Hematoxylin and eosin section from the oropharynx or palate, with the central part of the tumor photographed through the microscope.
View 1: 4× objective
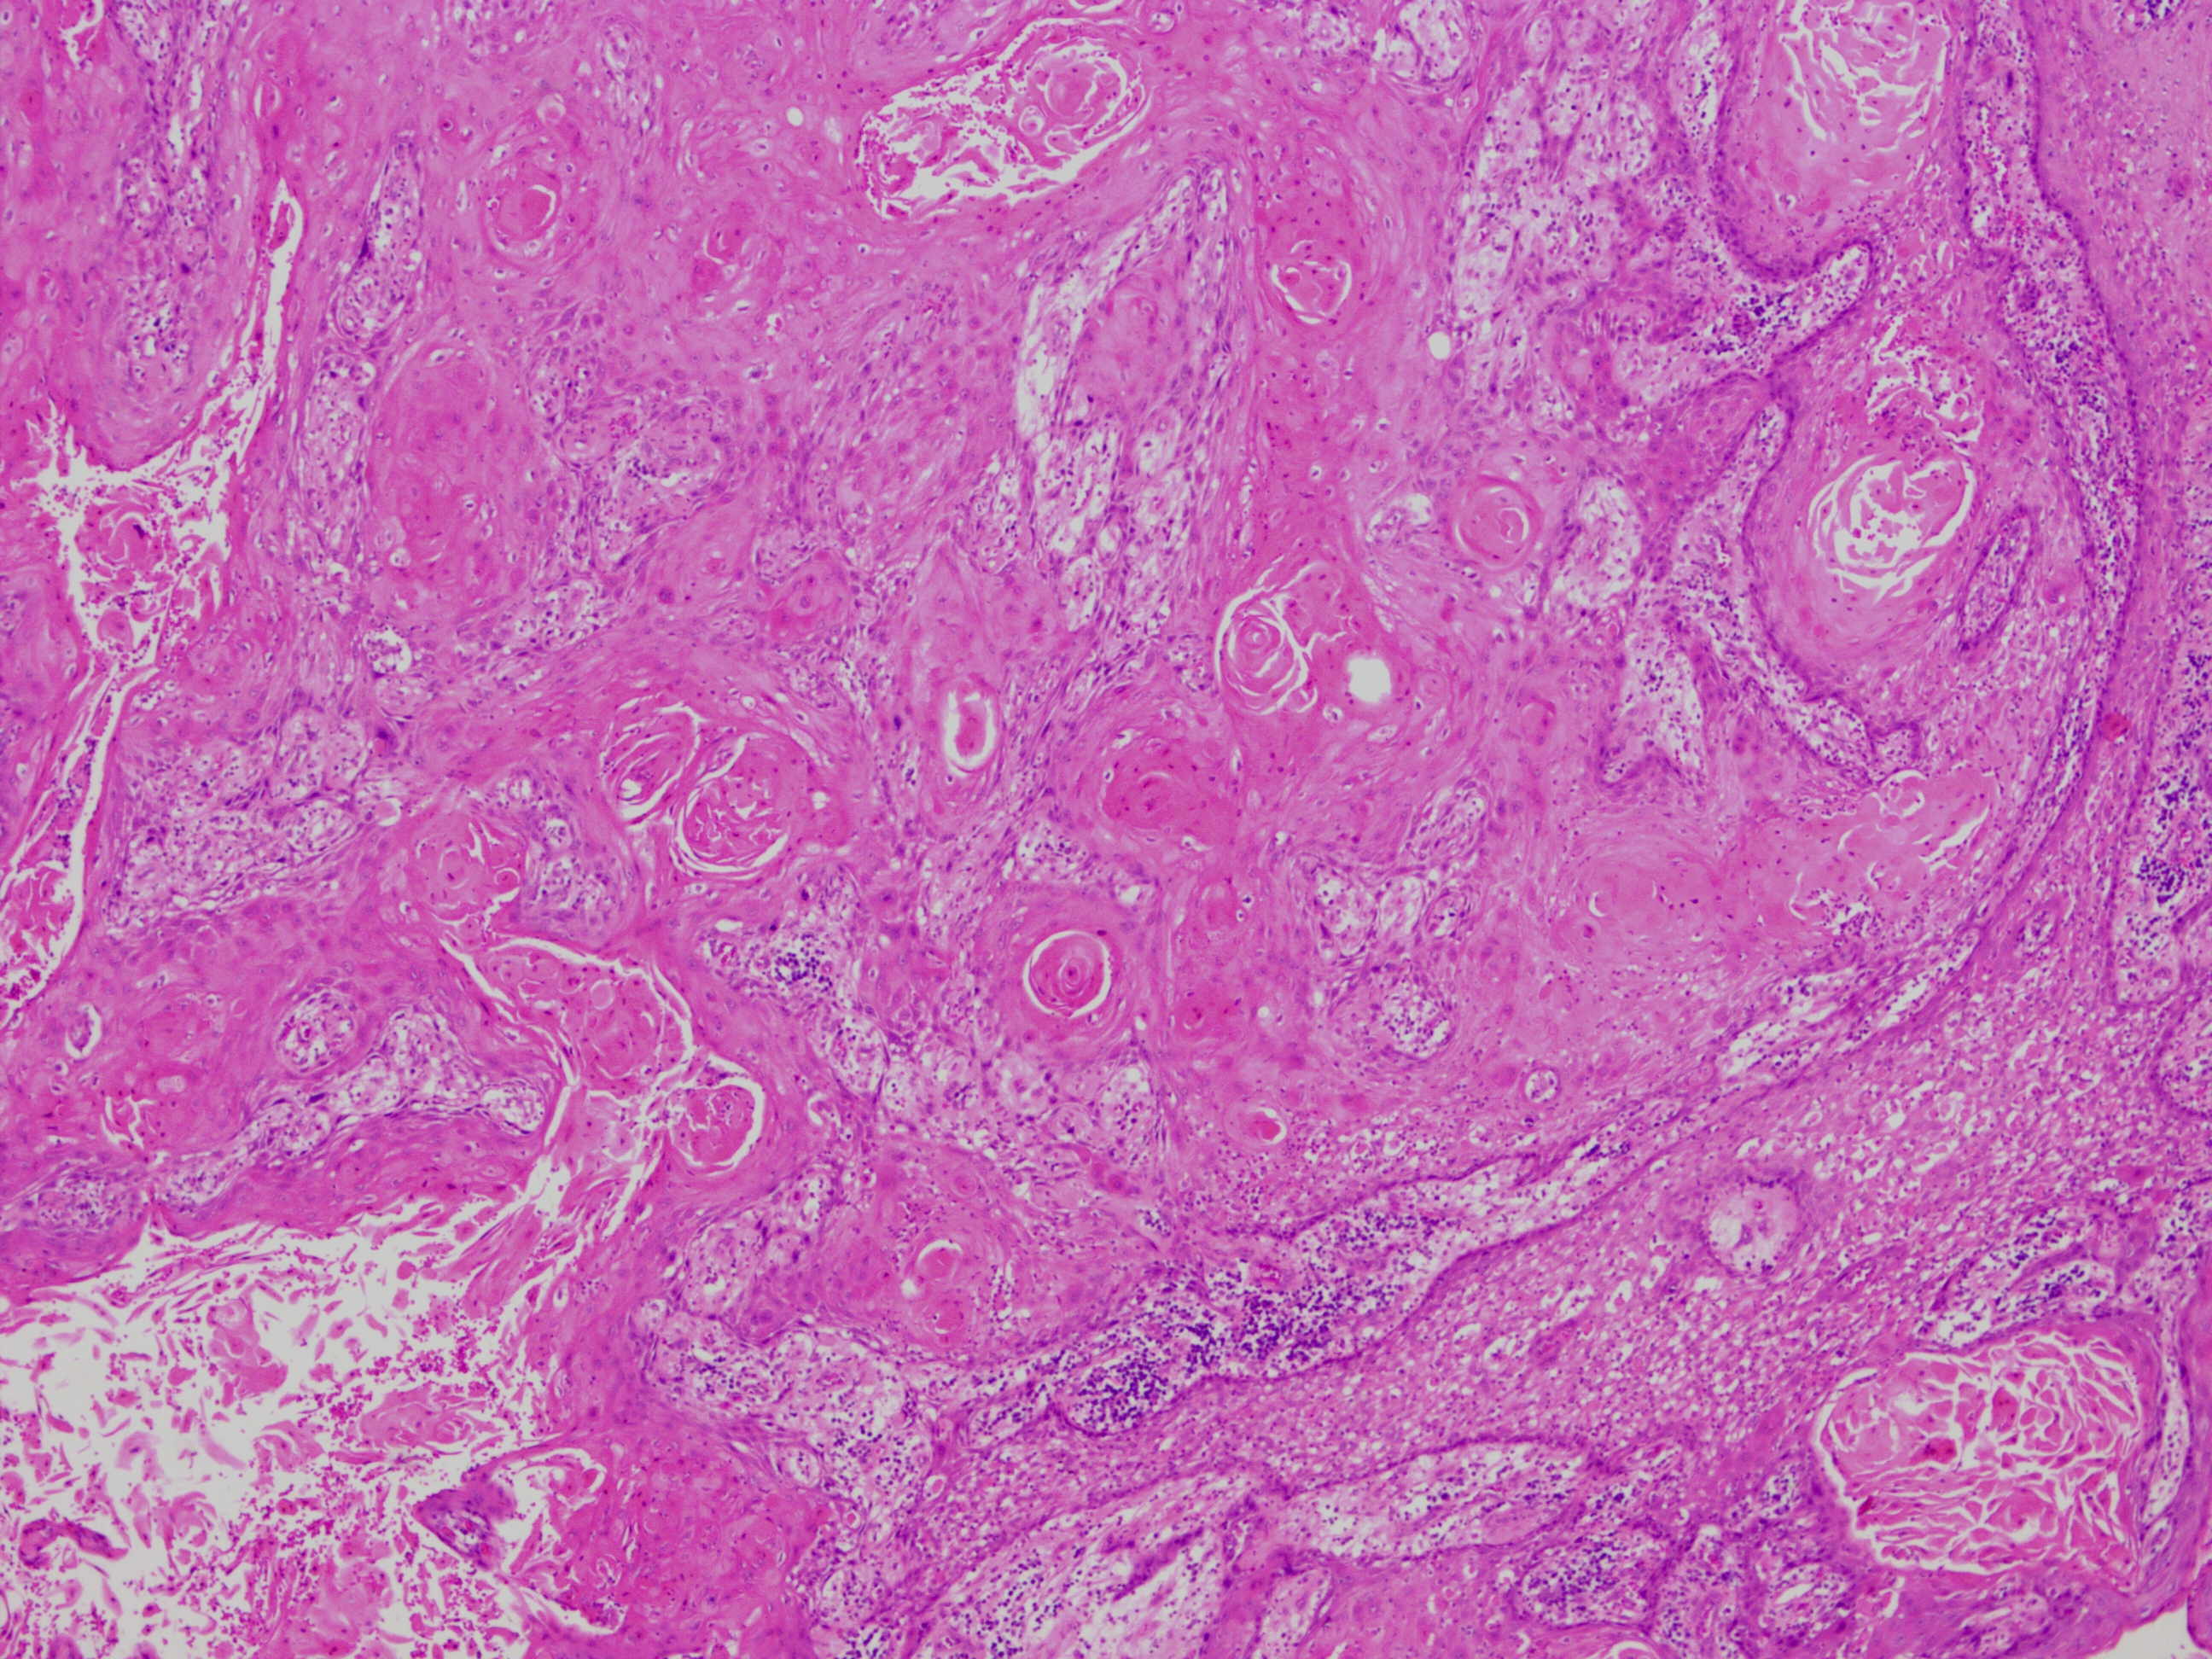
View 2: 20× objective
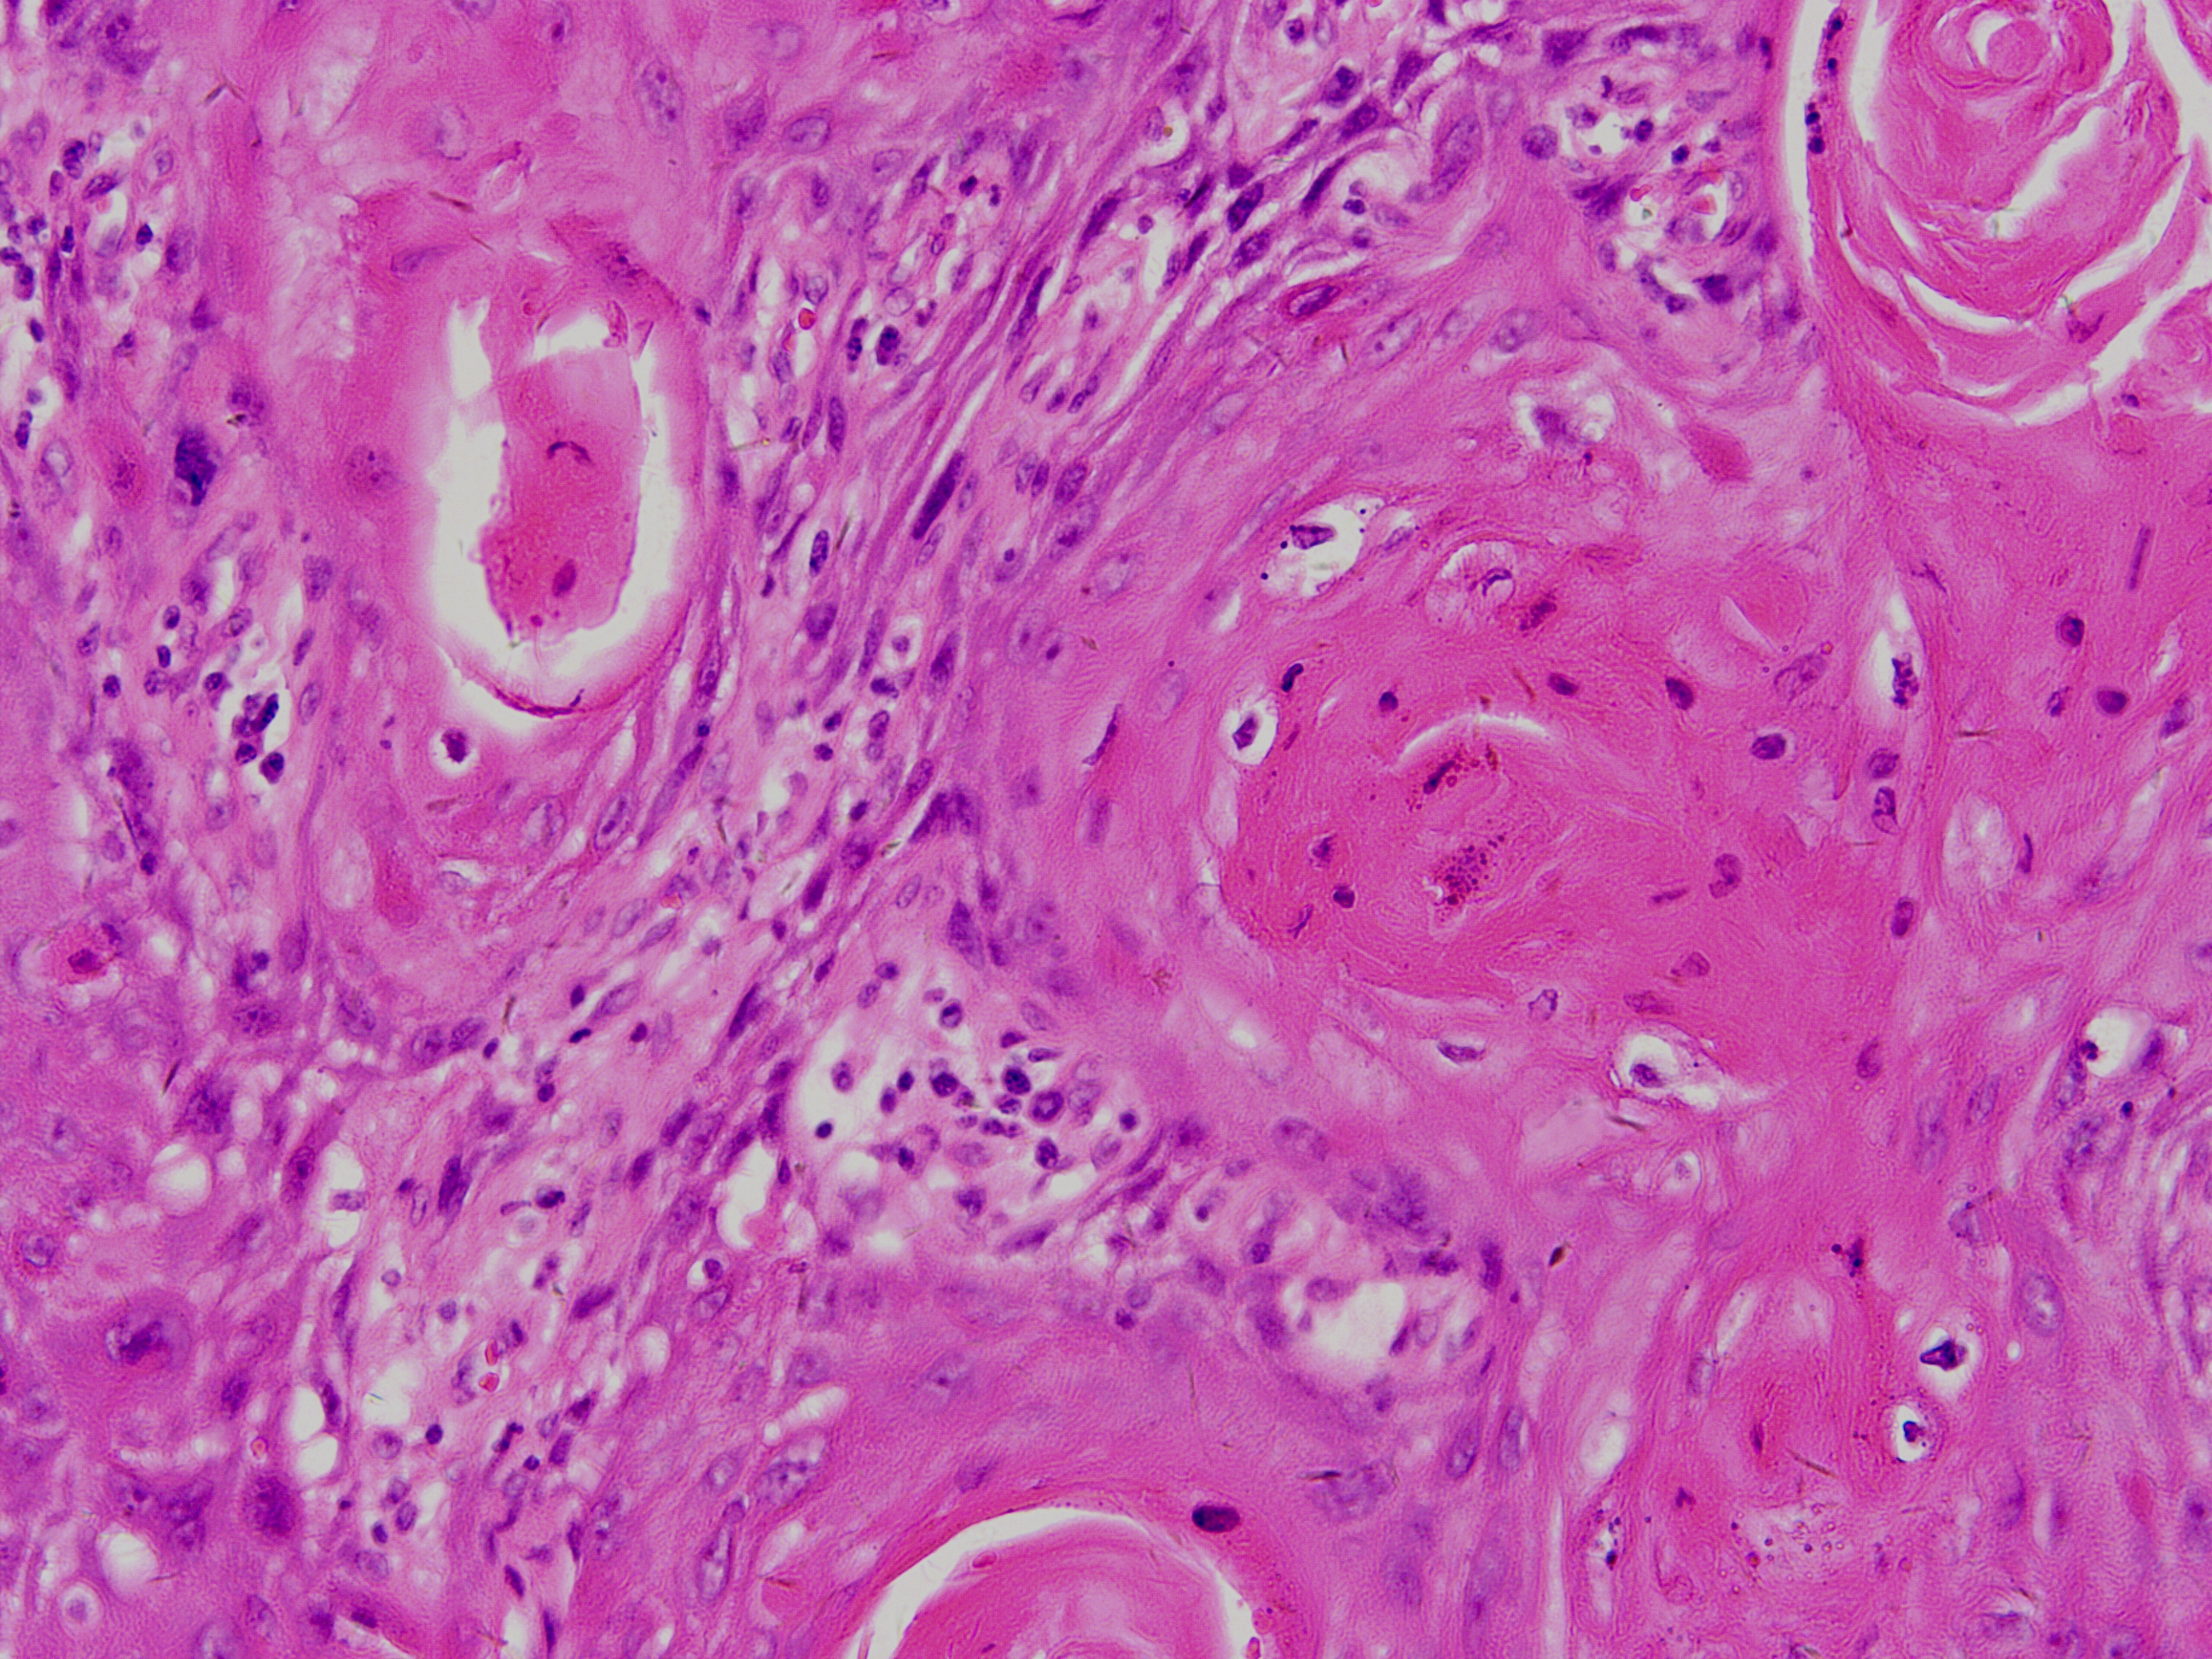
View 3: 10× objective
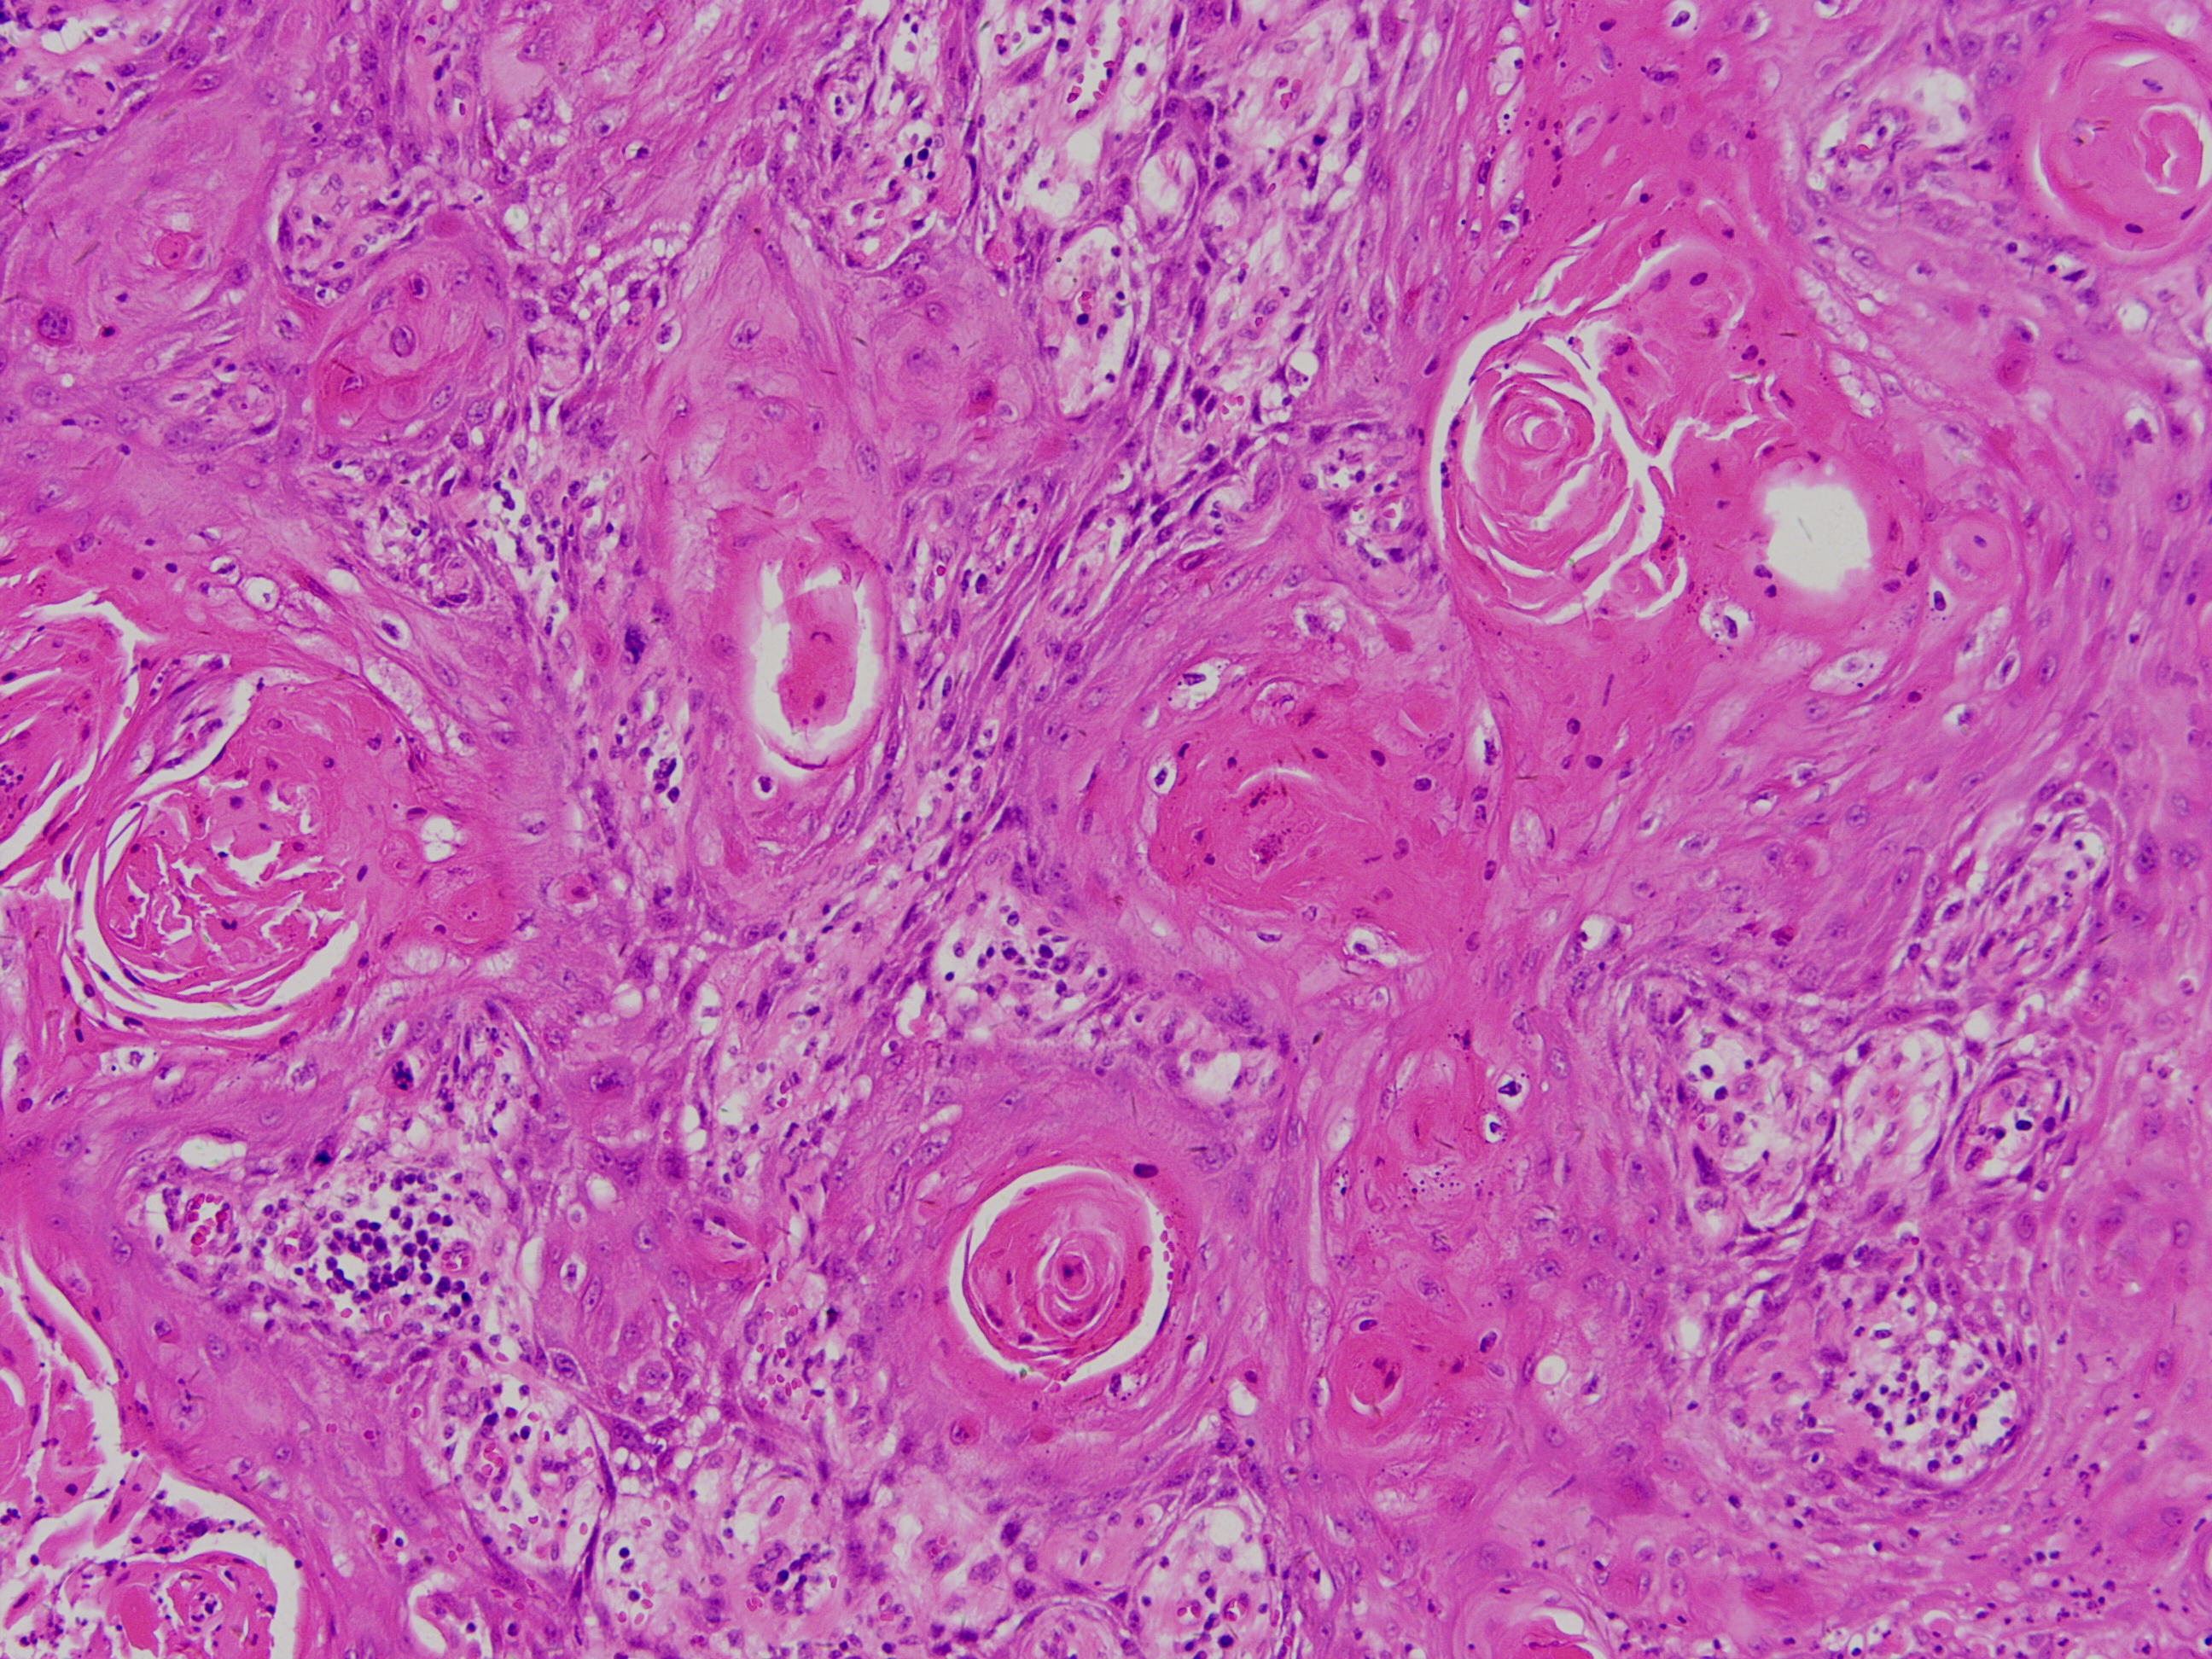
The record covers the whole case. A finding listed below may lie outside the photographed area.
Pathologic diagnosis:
Squamous cell carcinoma, well differentiated.
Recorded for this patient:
The record also documents lymph node metastasis. No evidence of perineural invasion (PNI) or intravascular tumor emboli is recorded. The resection margin was recorded as clear of tumor.